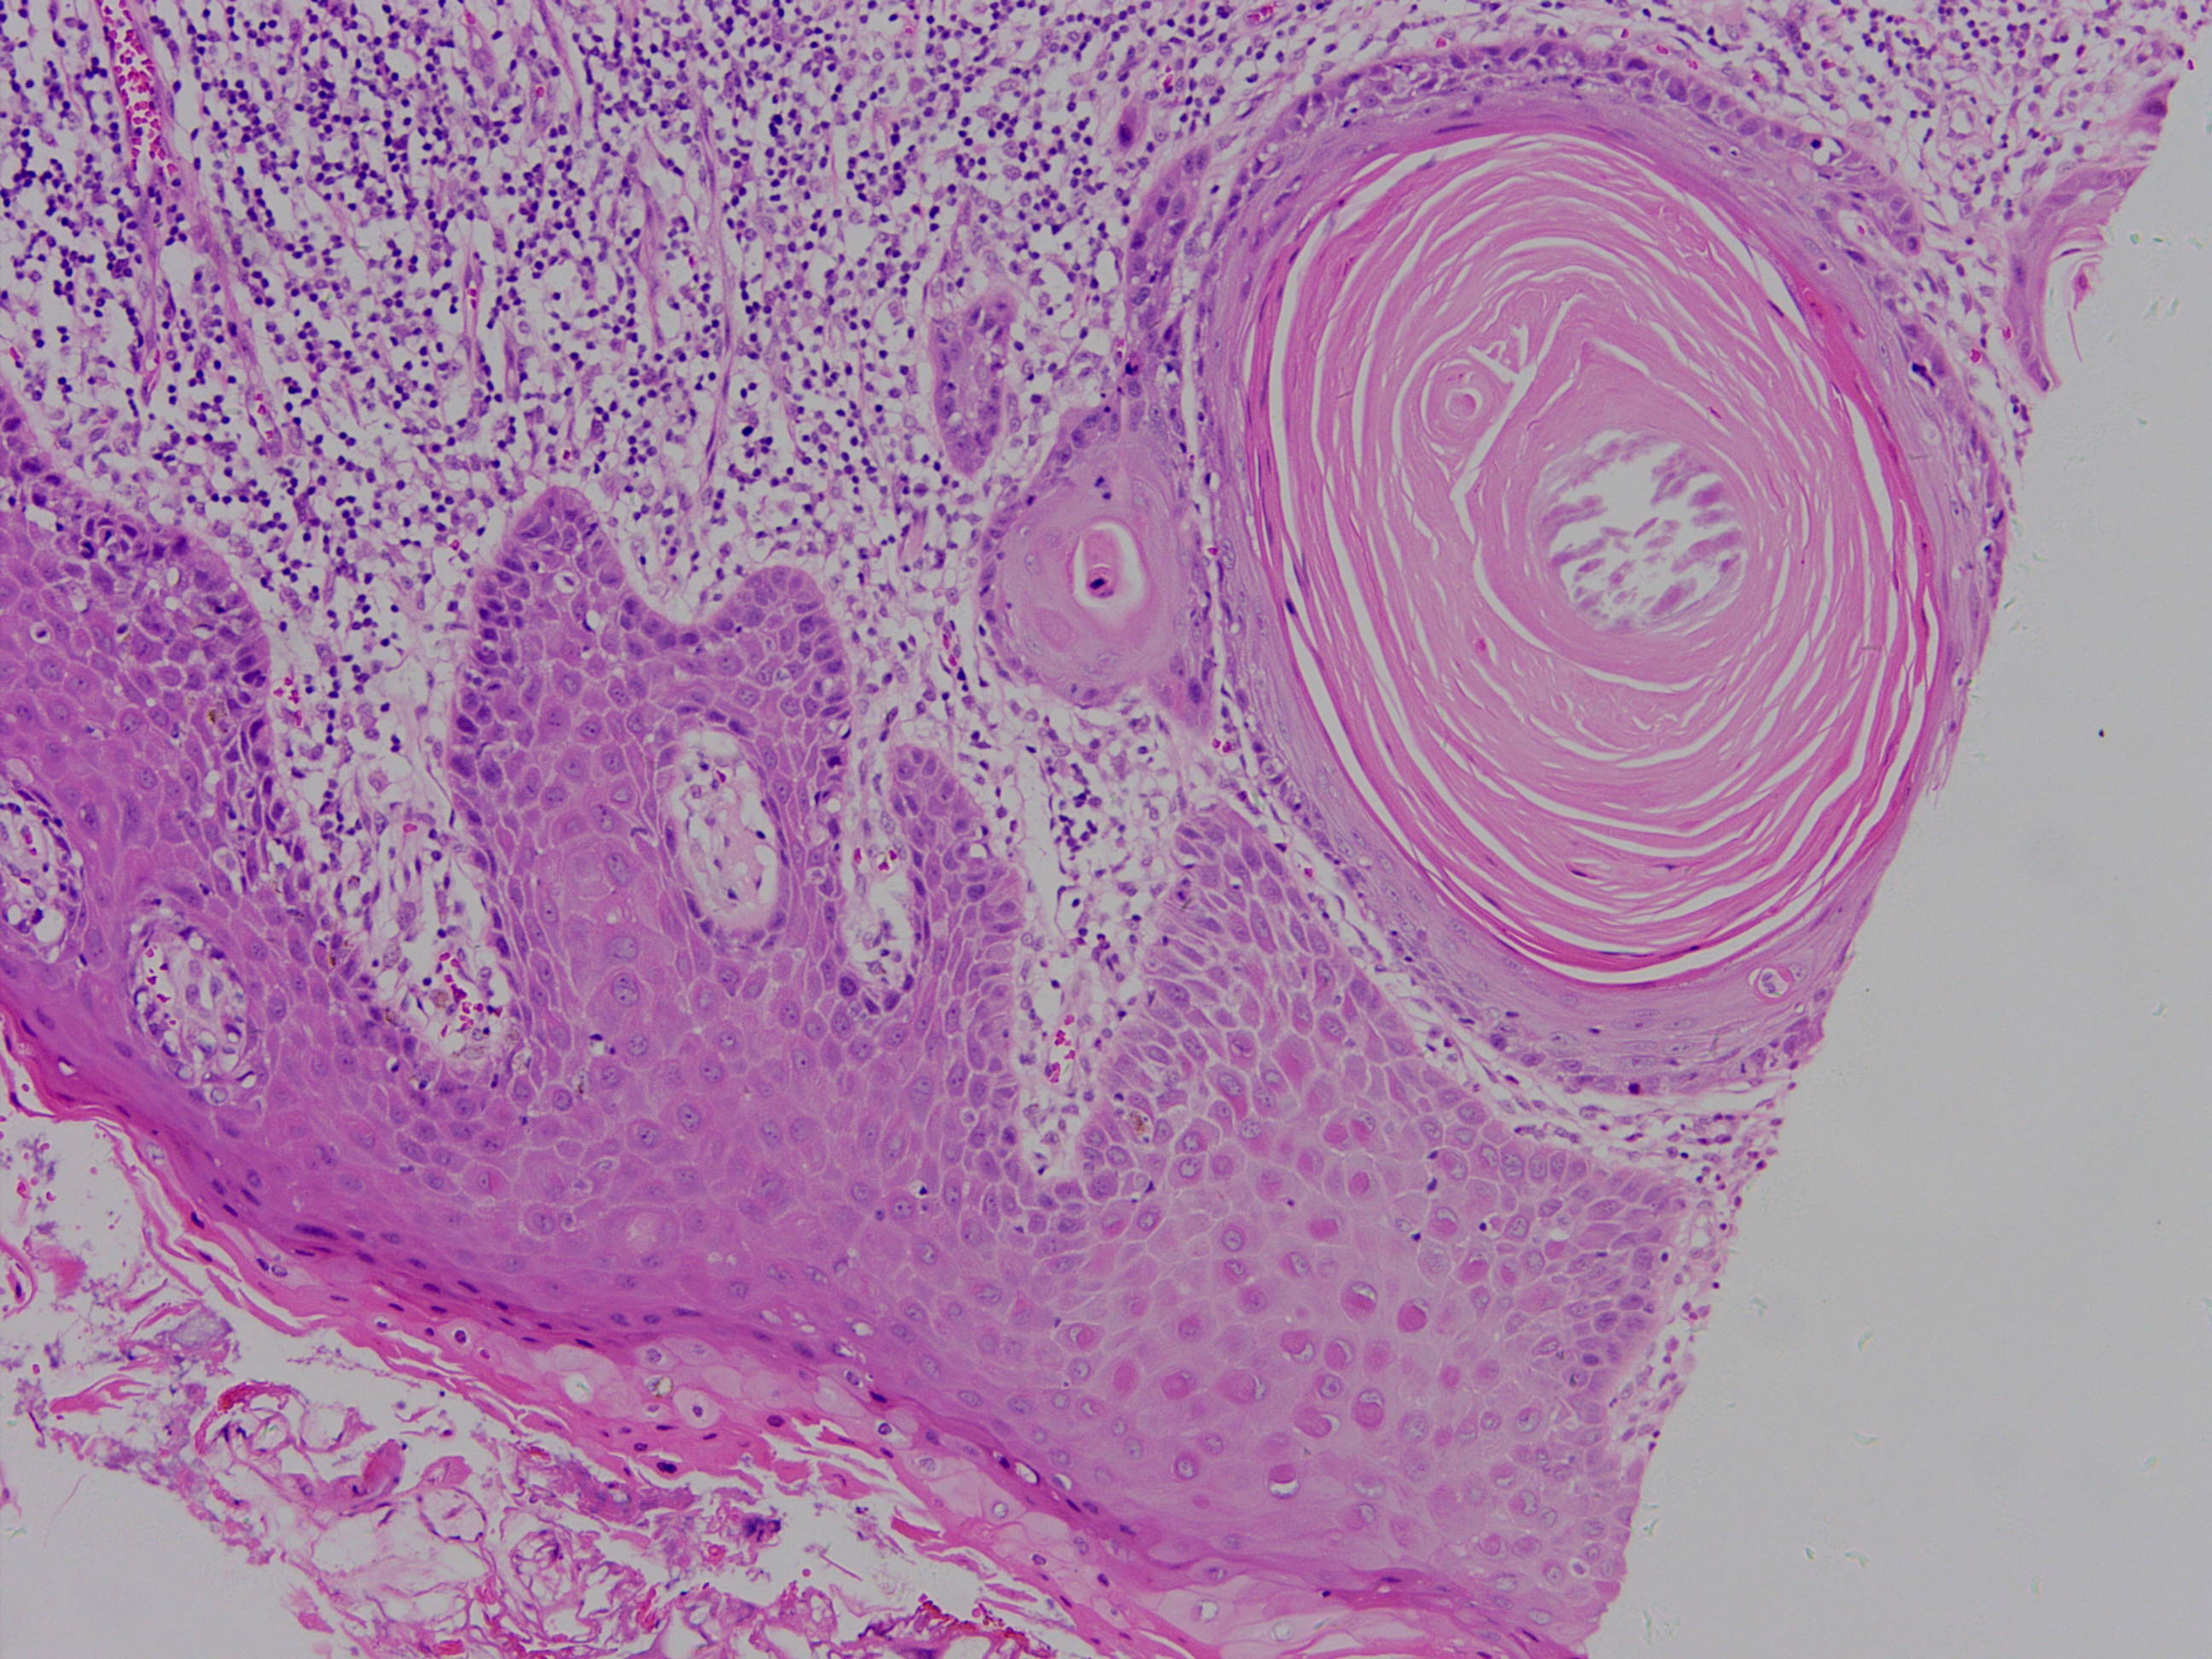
Above: ×100.
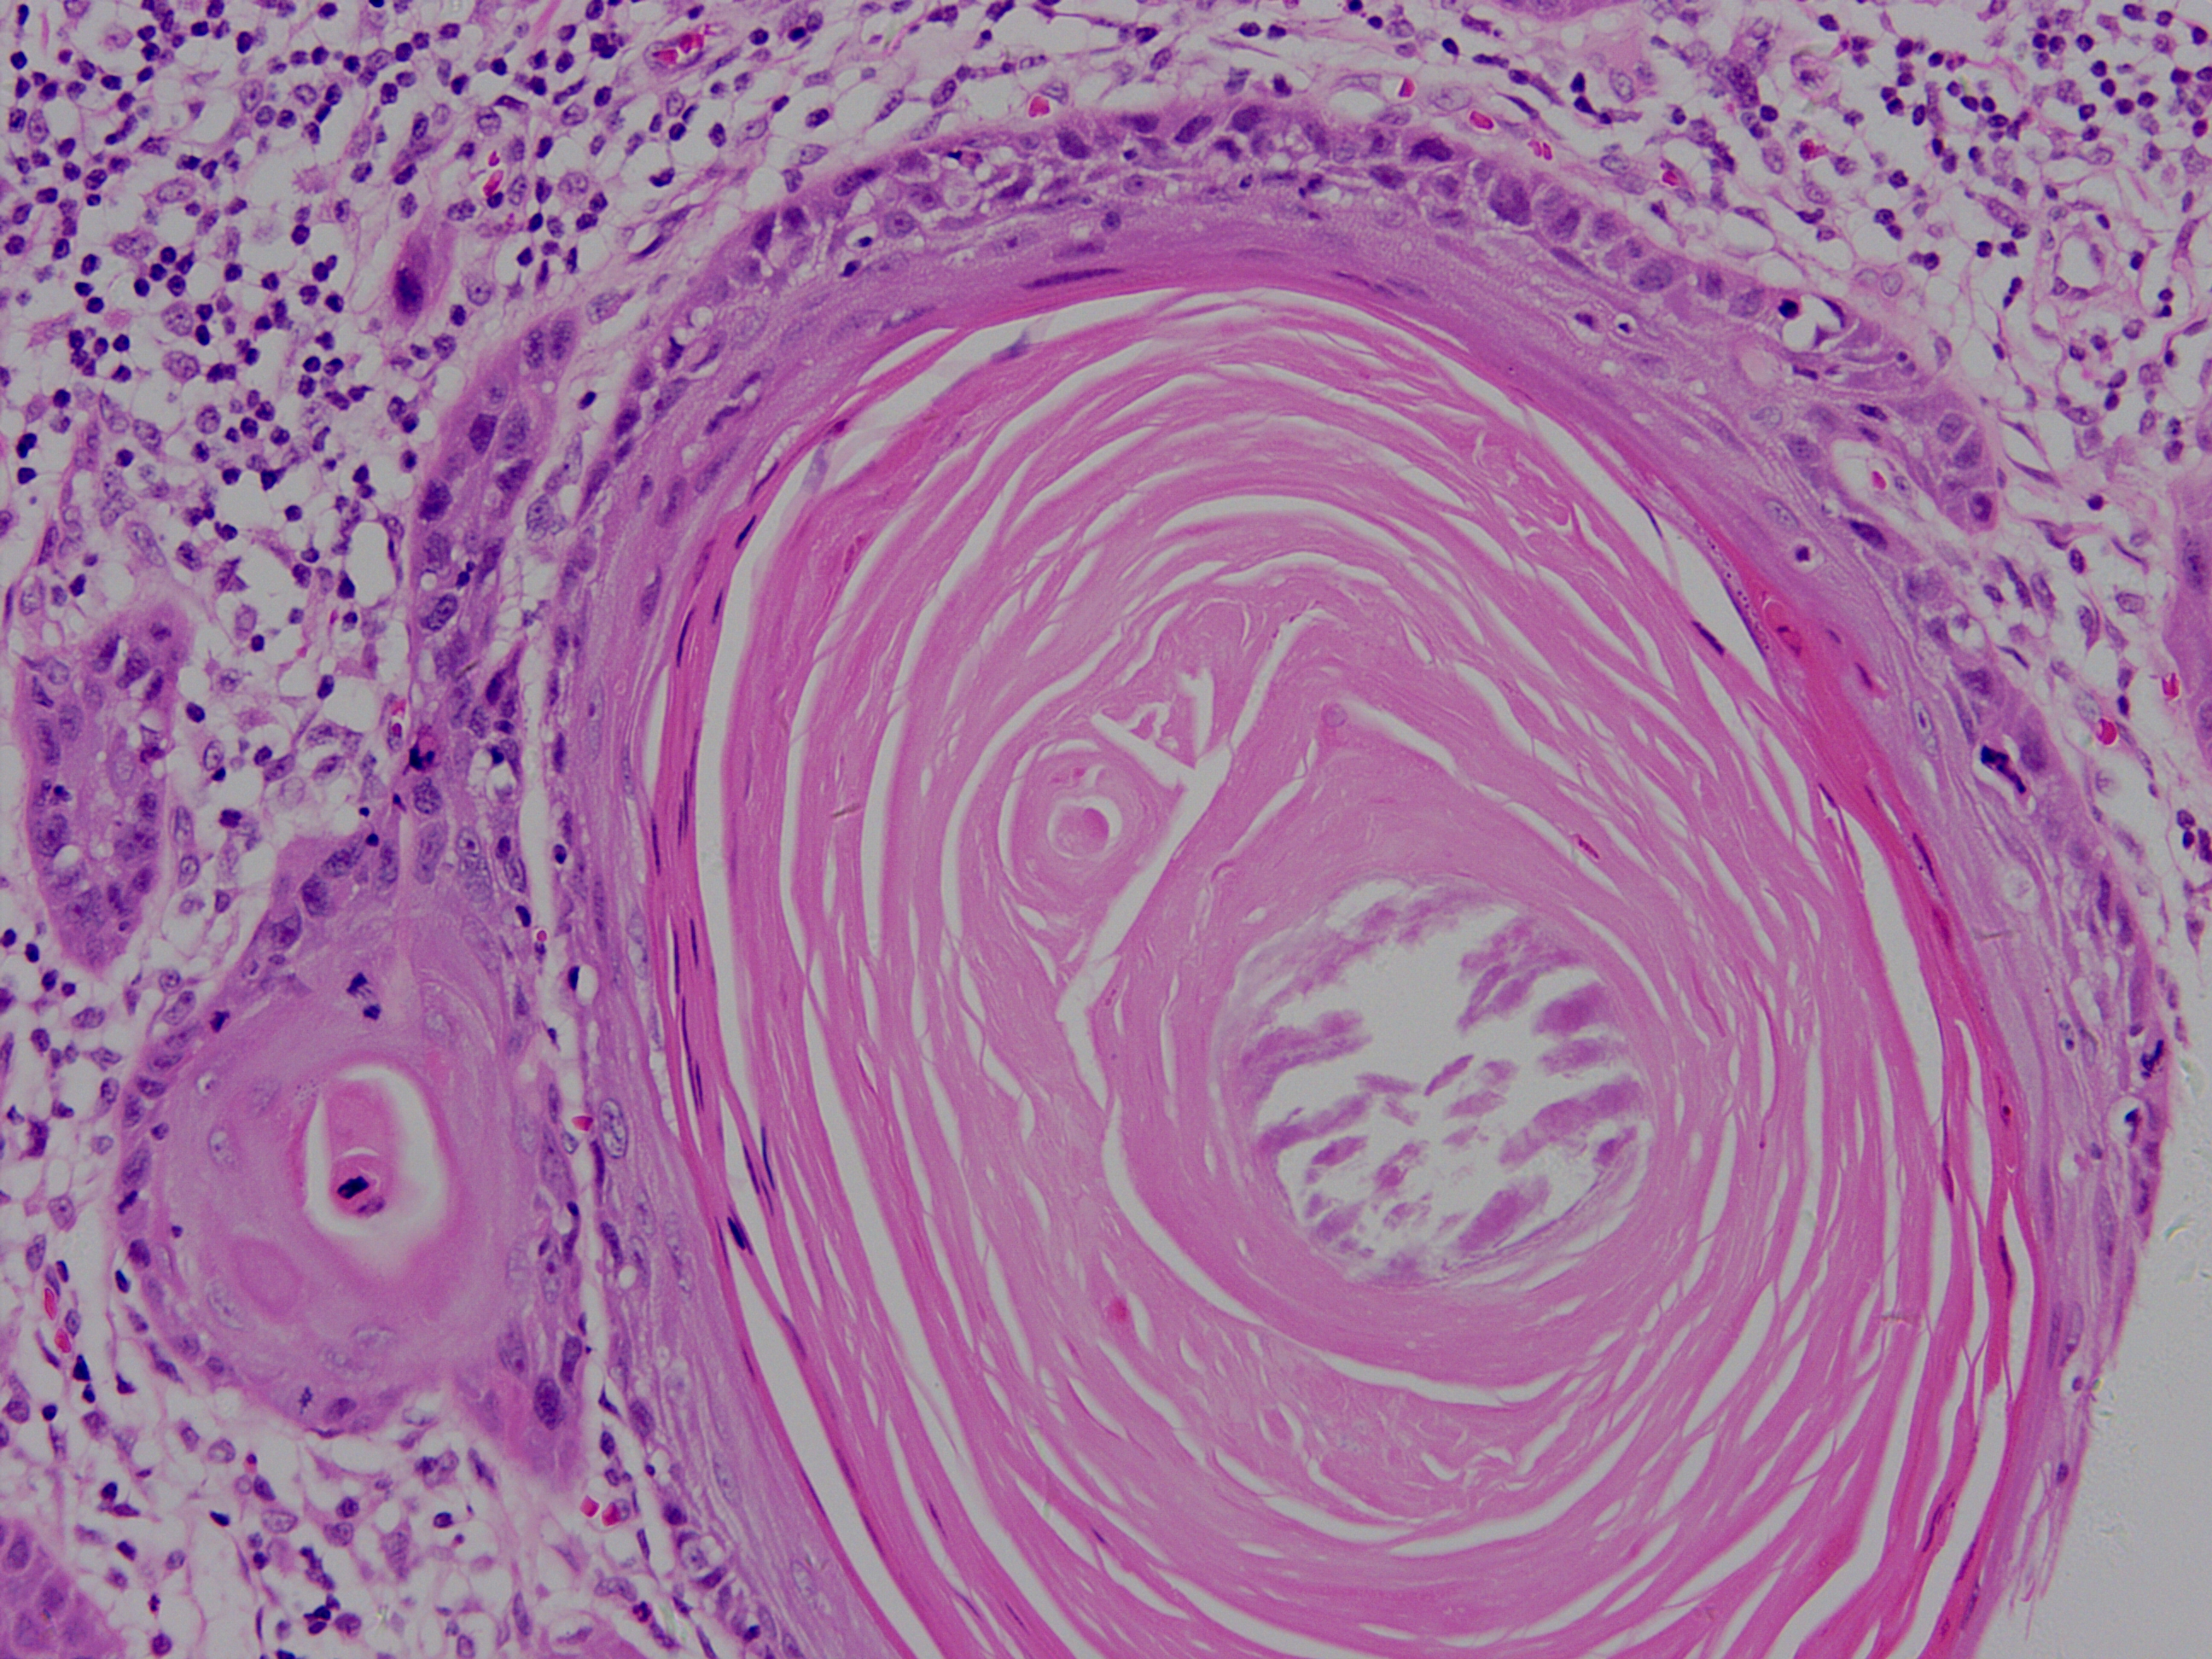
Above: ×200.
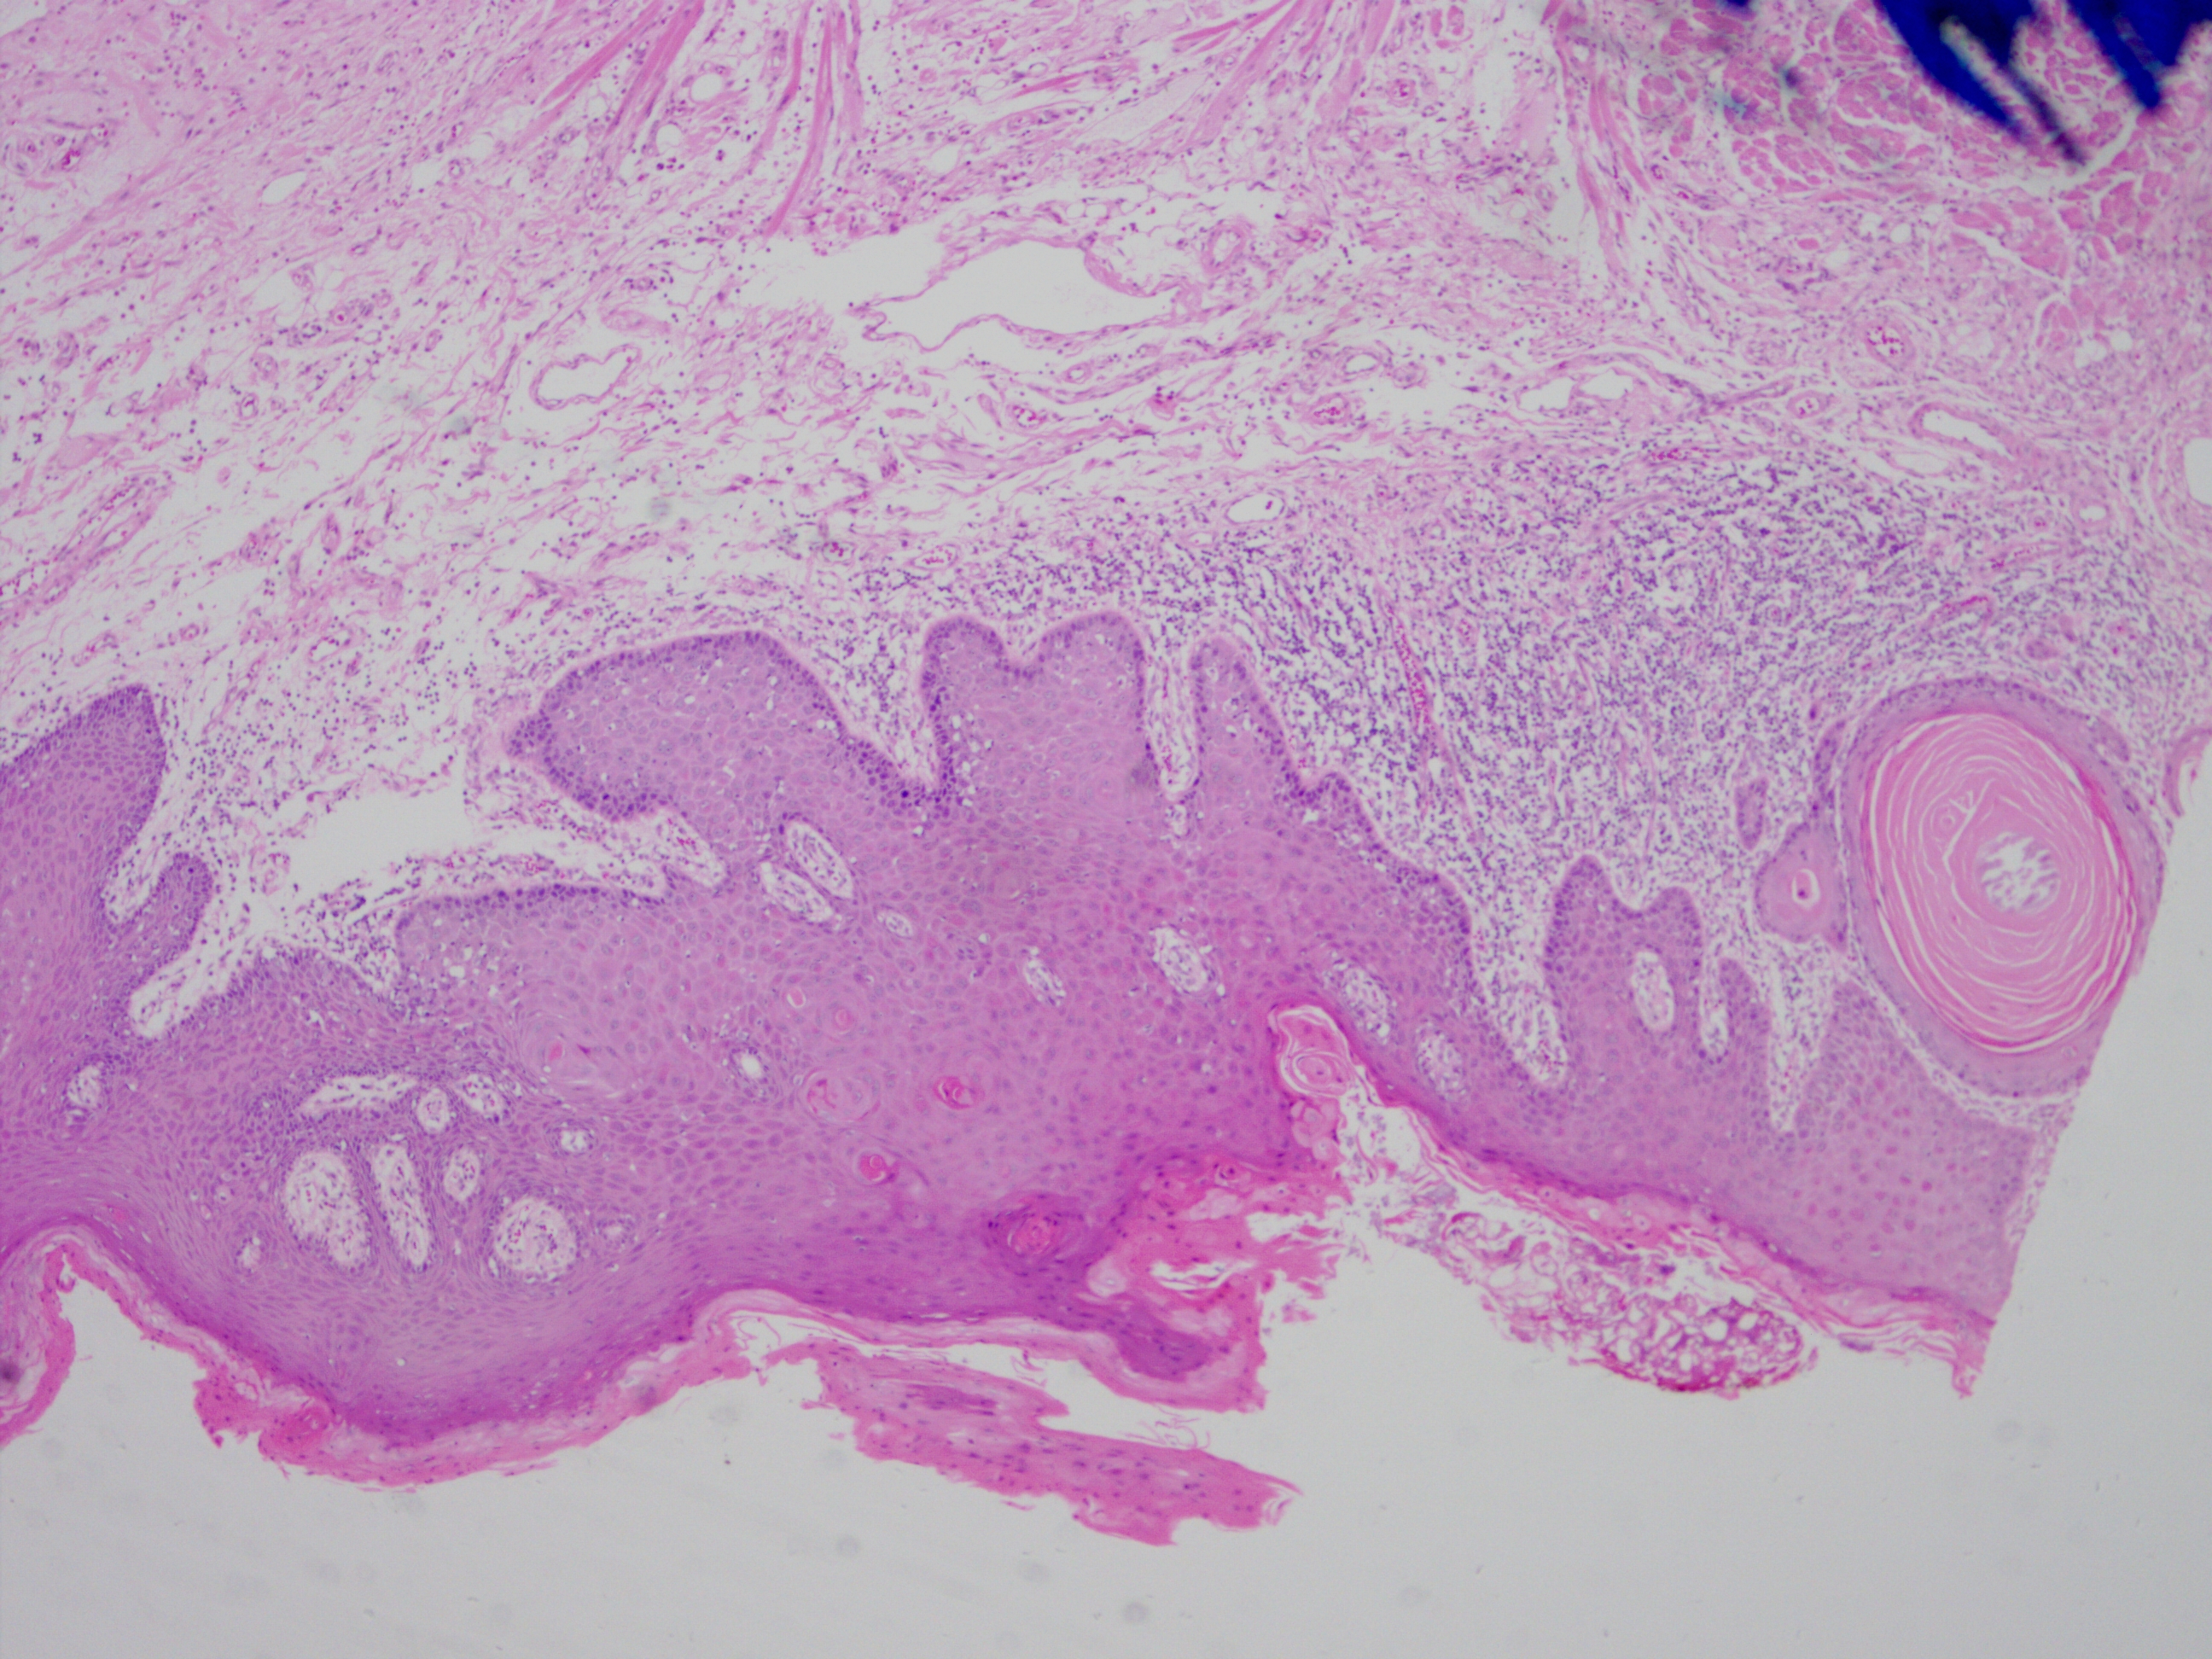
Above: ×40.
Histology of a lesion of the tongue (H&E). The pathologist photographed the lesion.
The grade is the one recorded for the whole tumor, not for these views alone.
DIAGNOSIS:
Squamous cell carcinoma, well differentiated.